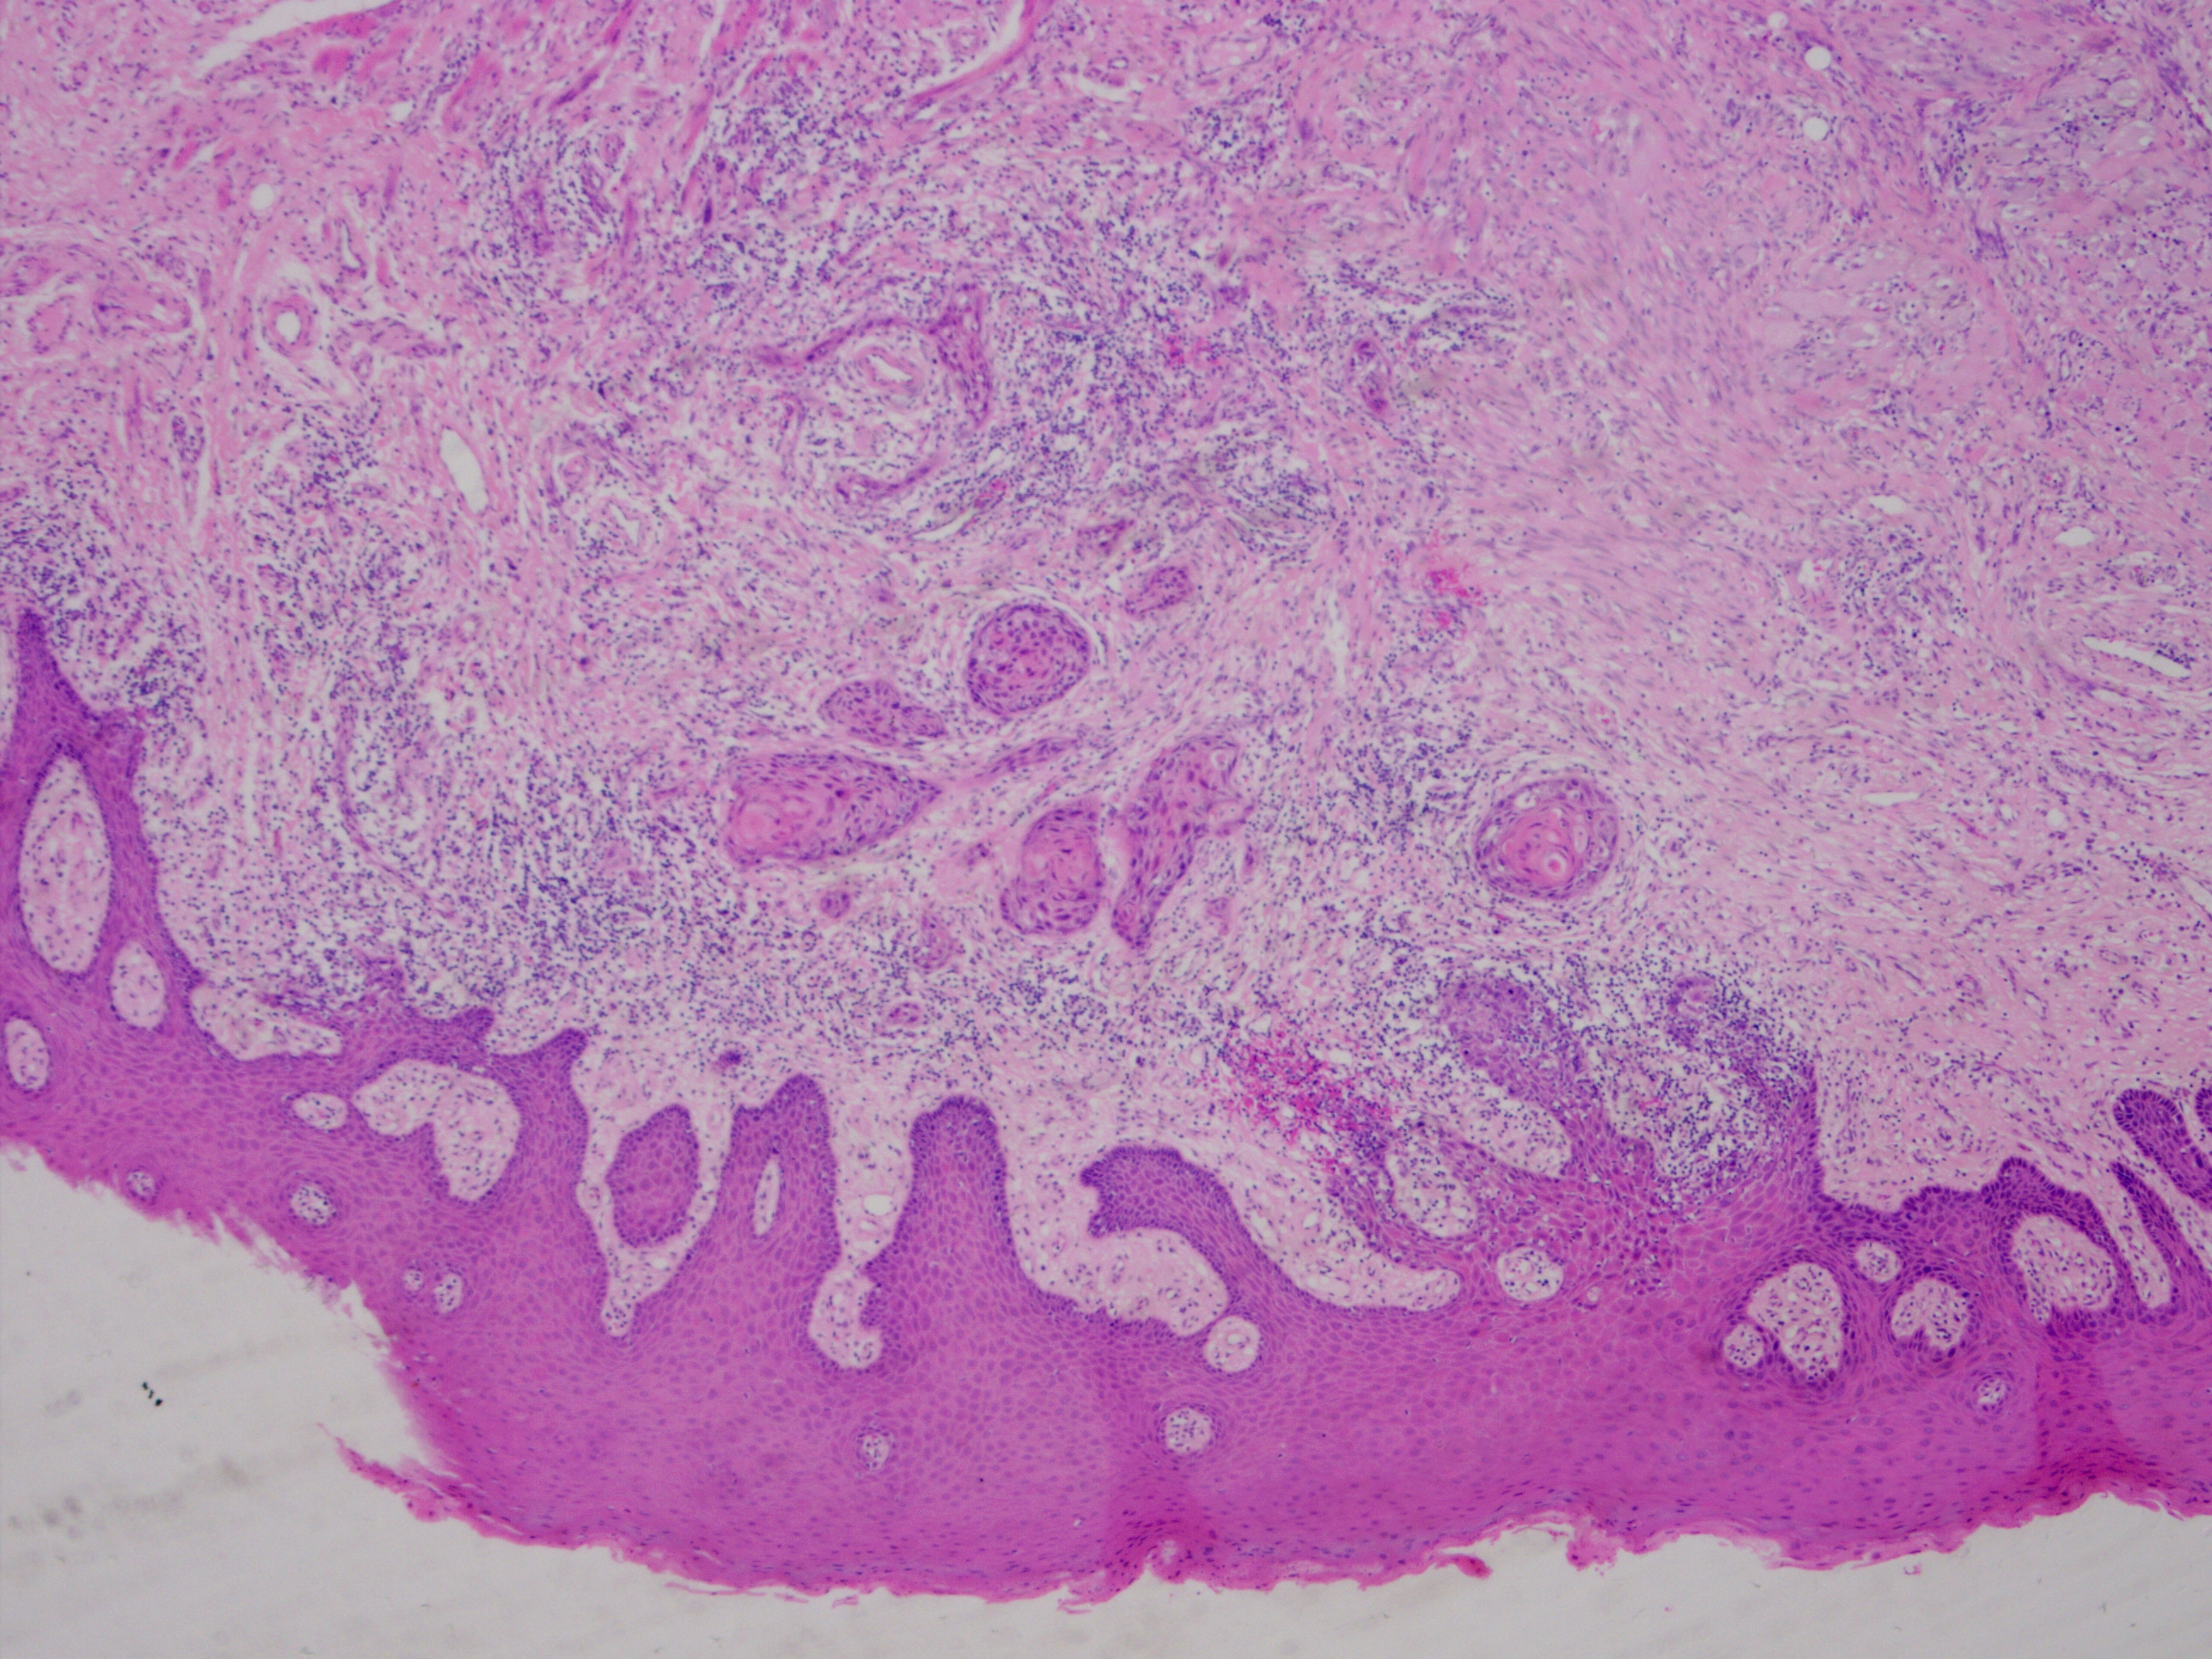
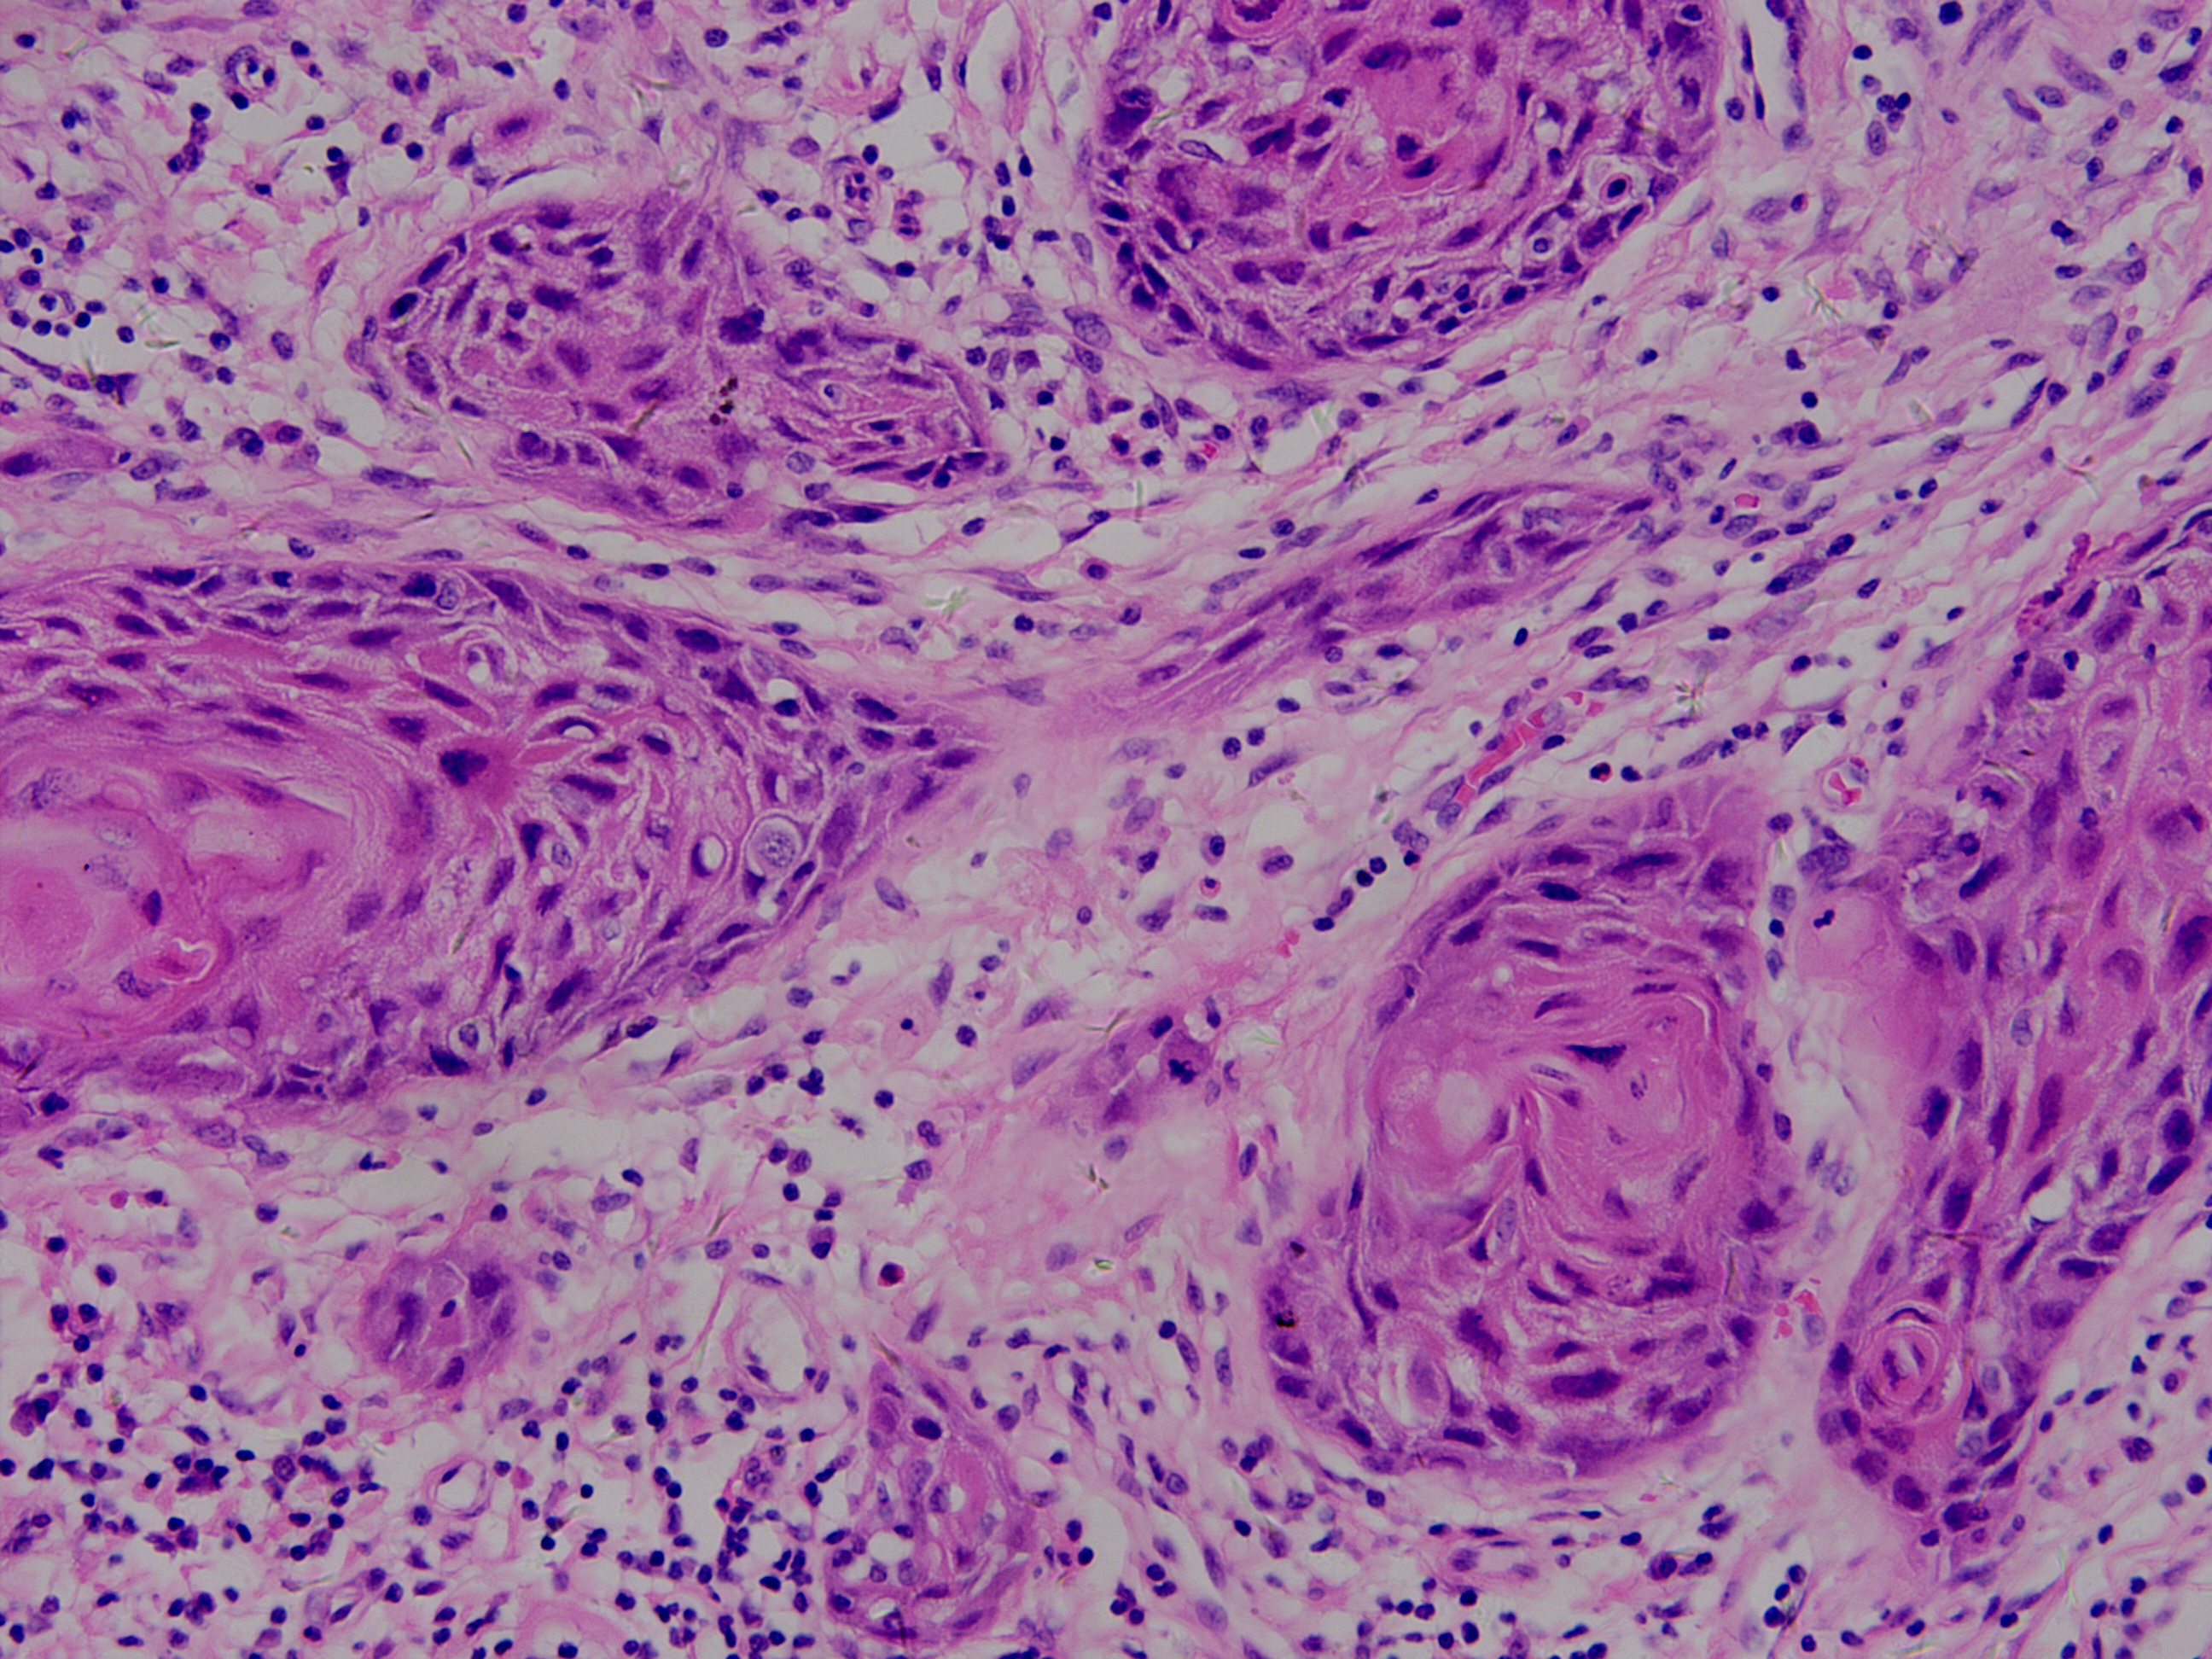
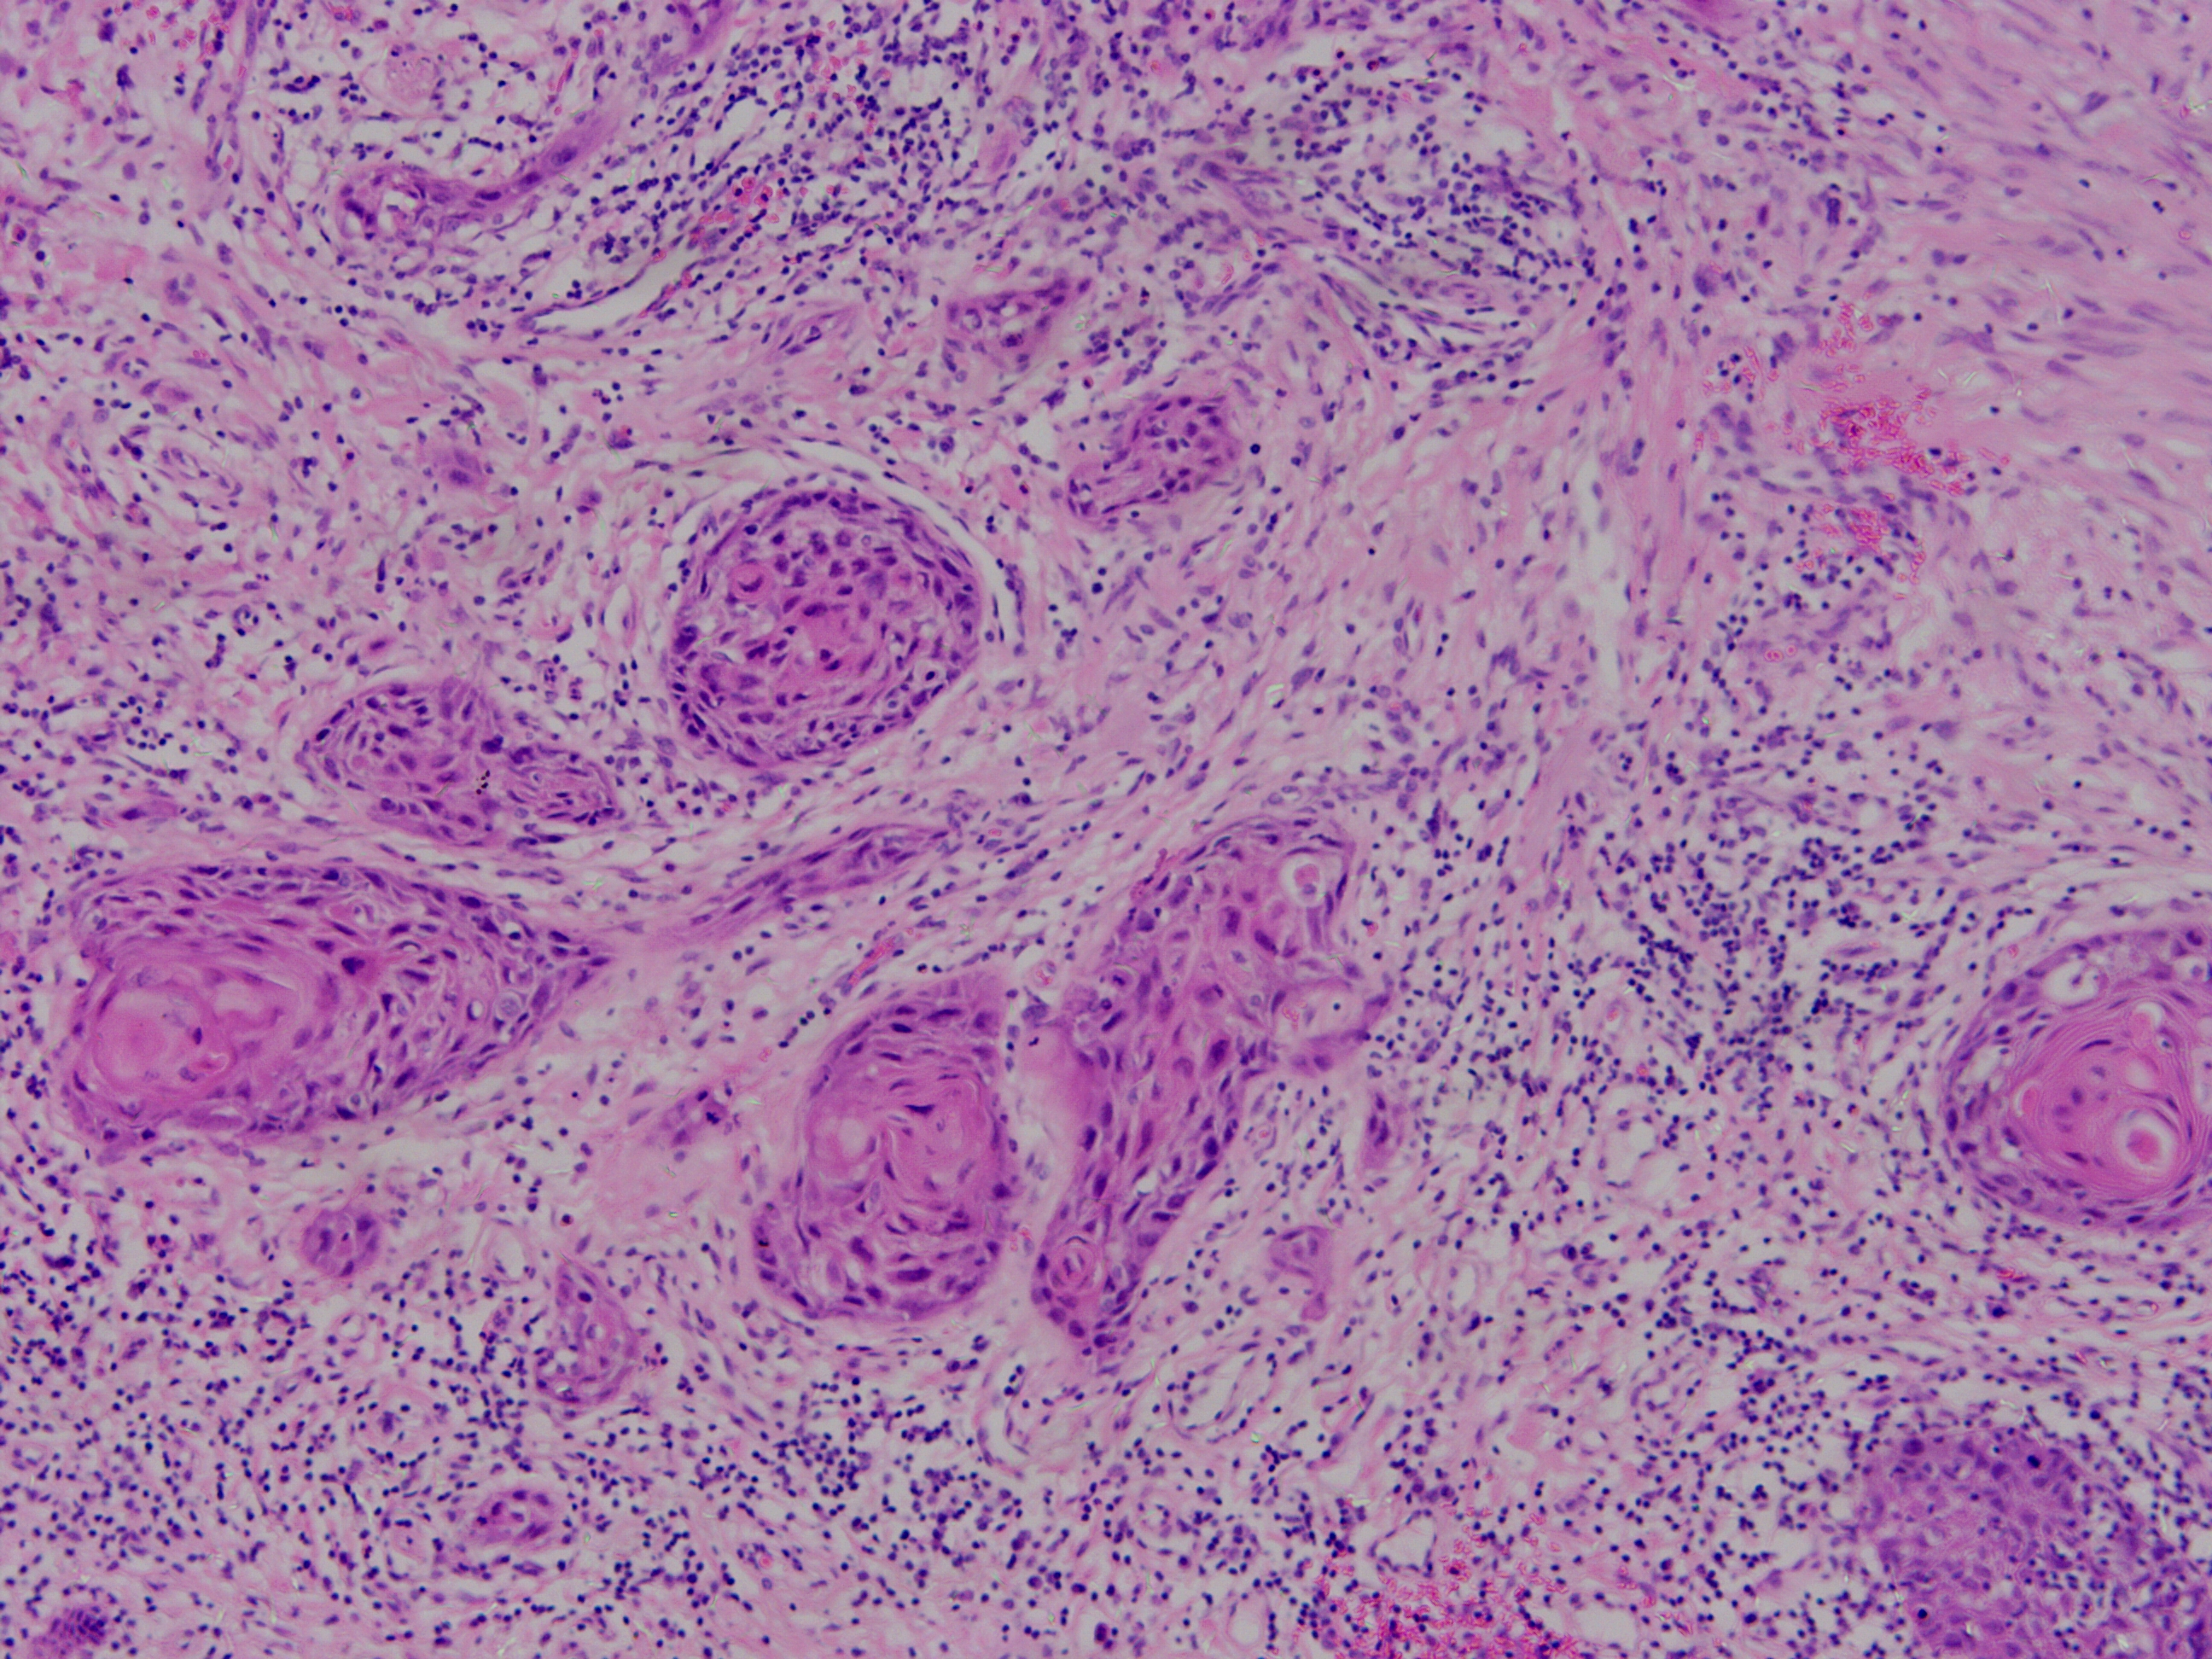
Light microscopy, hematoxylin and eosin stain, tissue from the tongue. In view is the tumor at ×40, ×200 and ×100, in that order.
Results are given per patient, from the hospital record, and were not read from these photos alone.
Pathology gave a diagnosis of squamous cell carcinoma (SCC), moderately differentiated. The record shows no vascular invasion, perineural invasion or lymph node metastasis. The surgical margin was clear of tumor.